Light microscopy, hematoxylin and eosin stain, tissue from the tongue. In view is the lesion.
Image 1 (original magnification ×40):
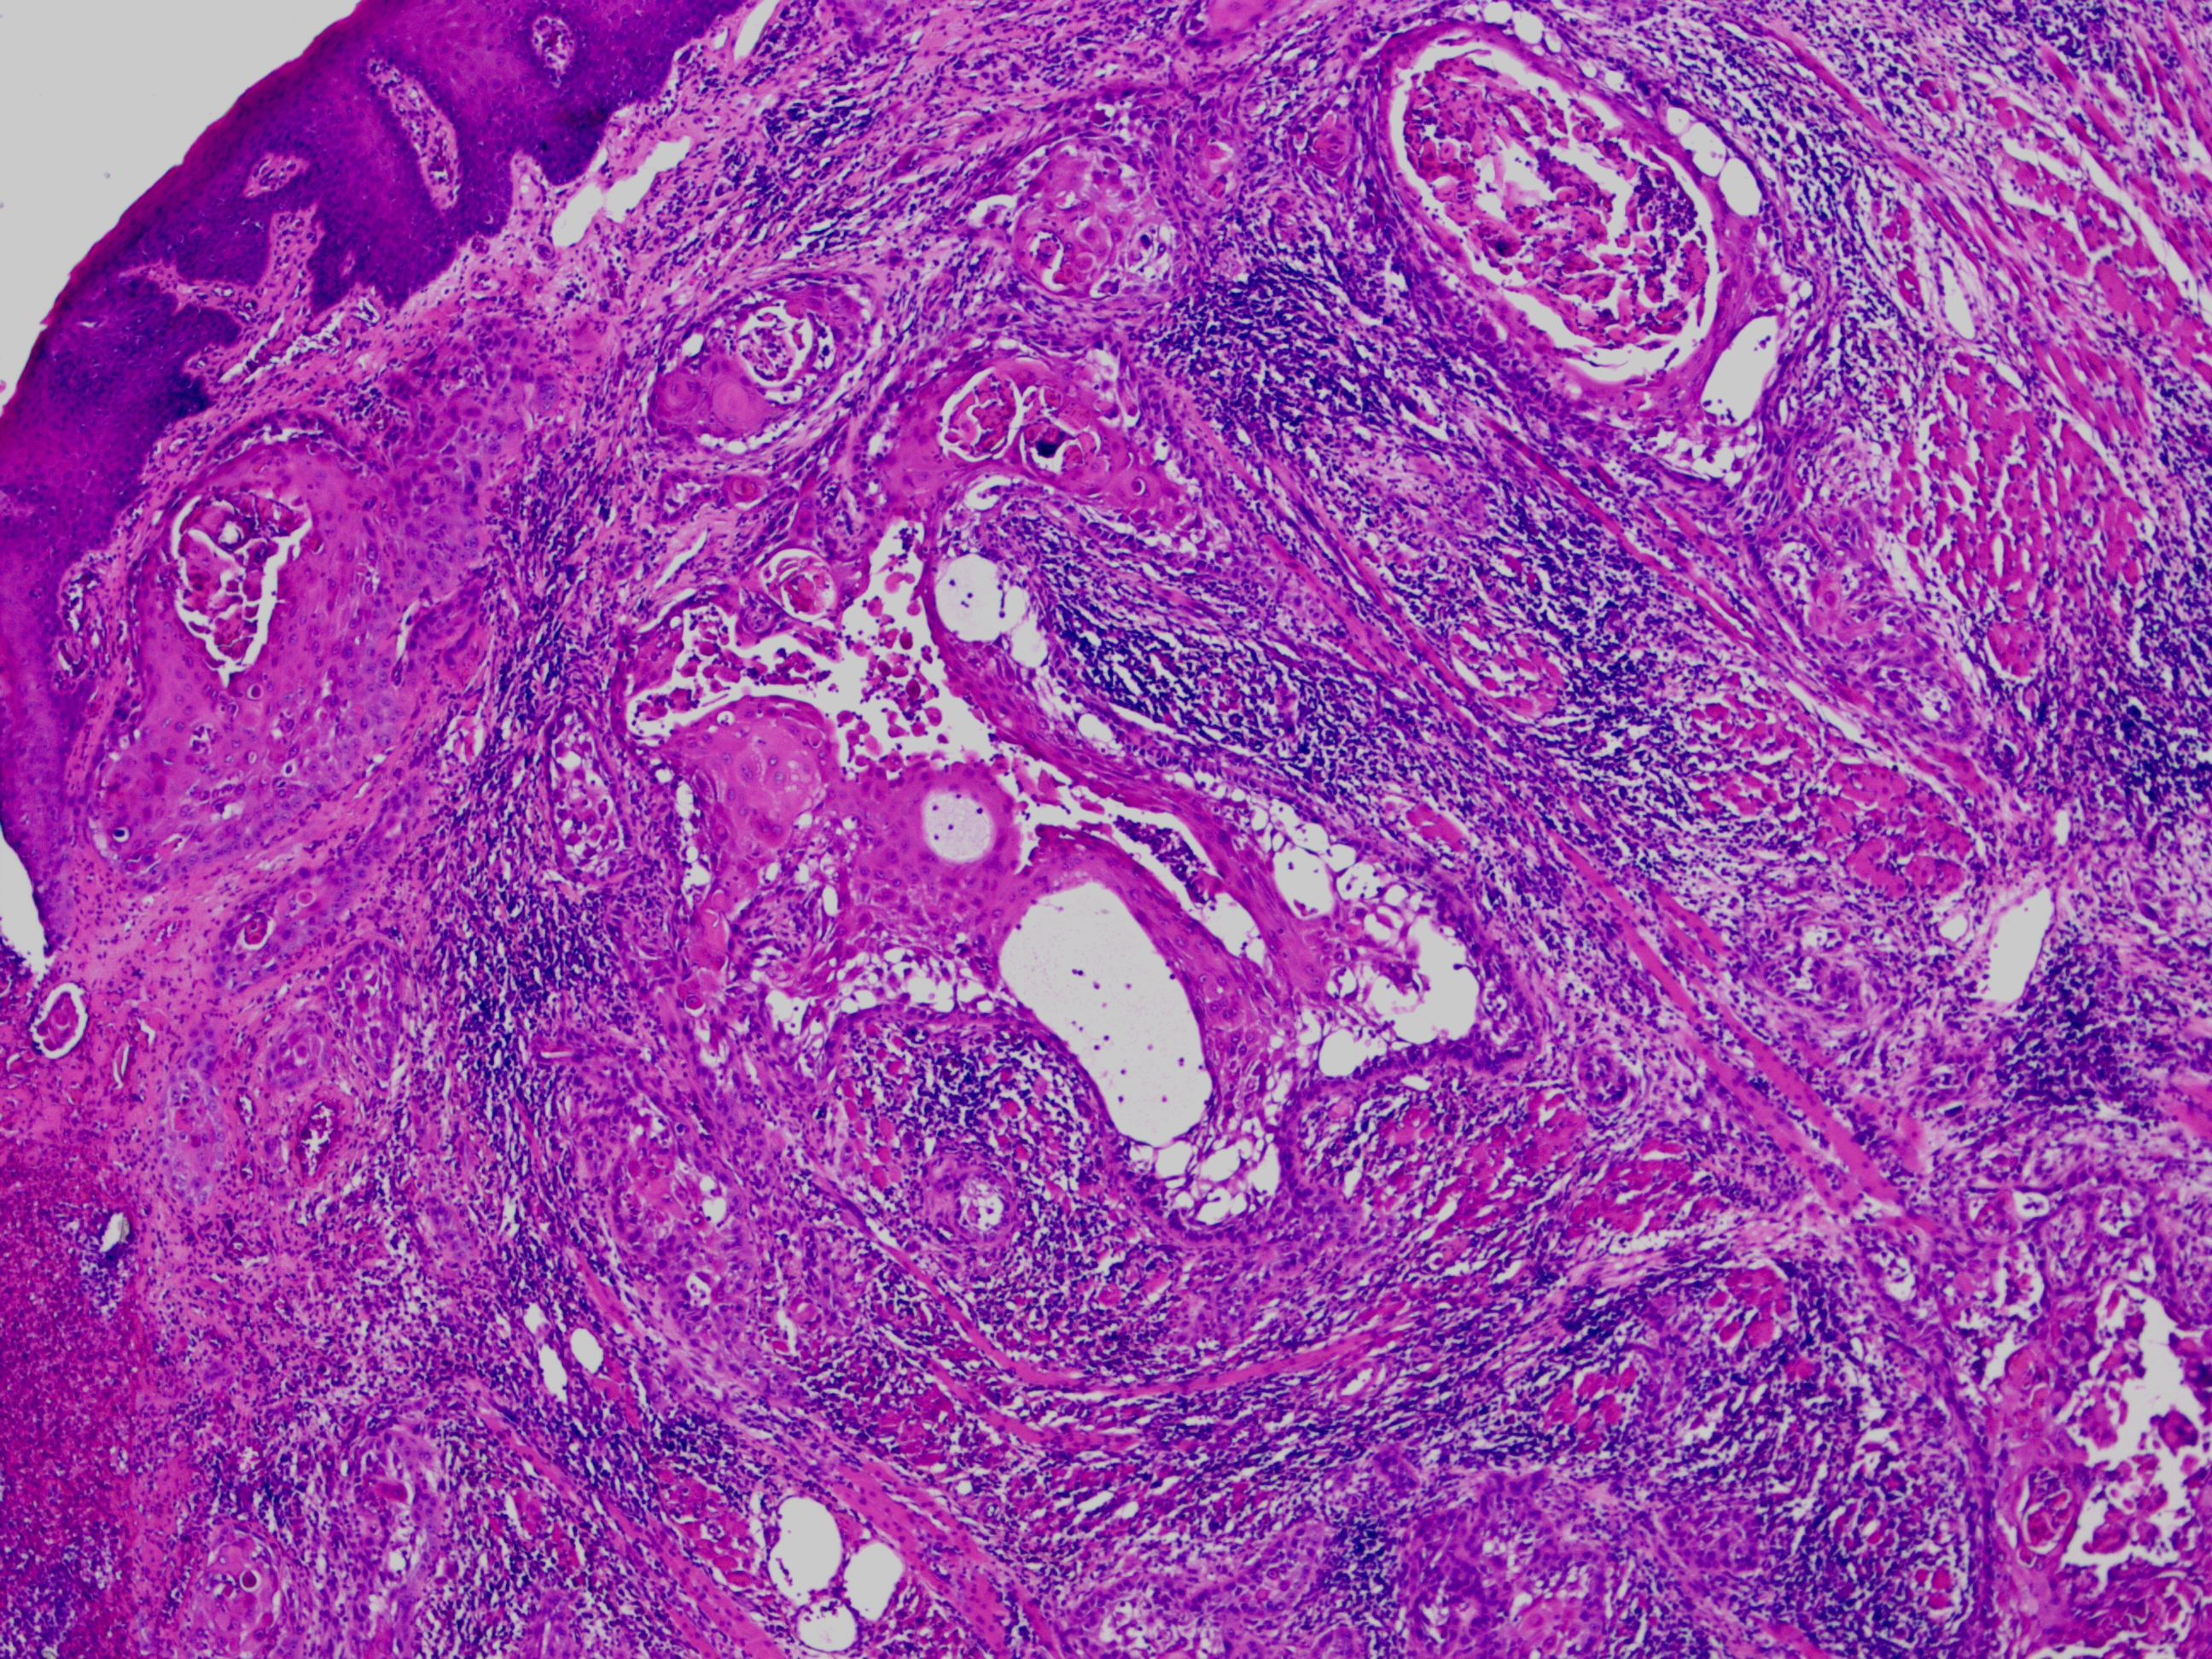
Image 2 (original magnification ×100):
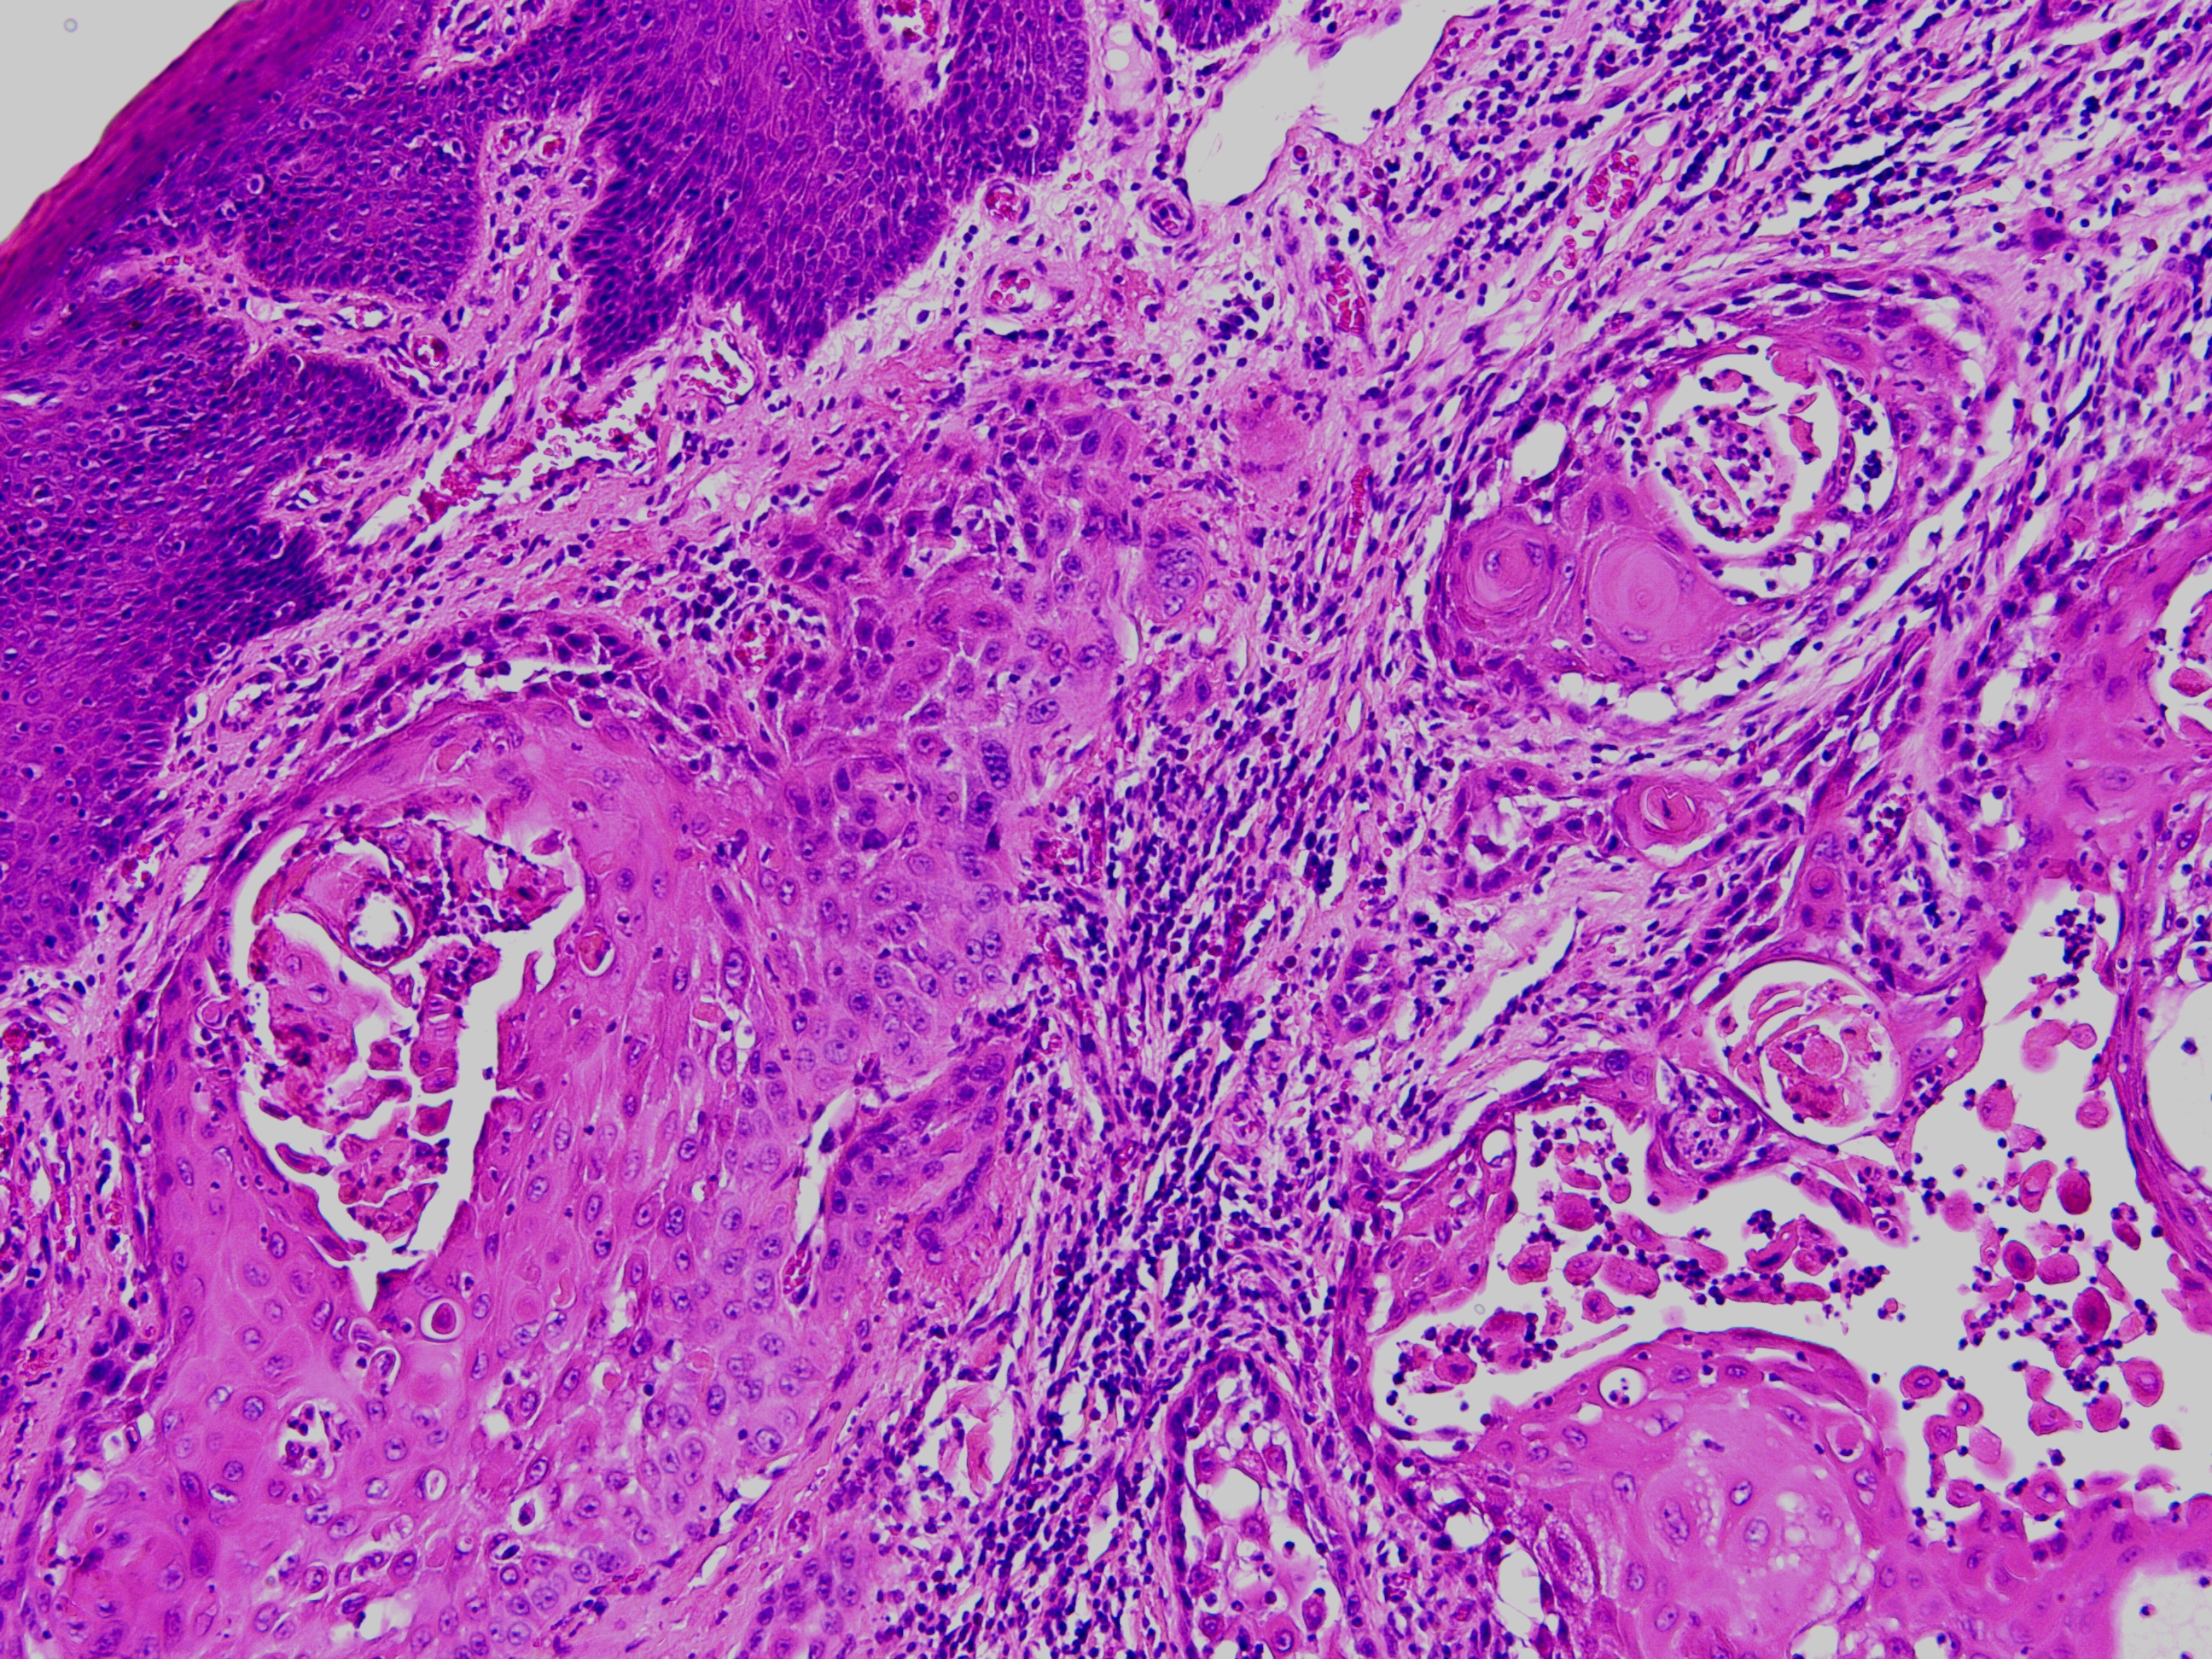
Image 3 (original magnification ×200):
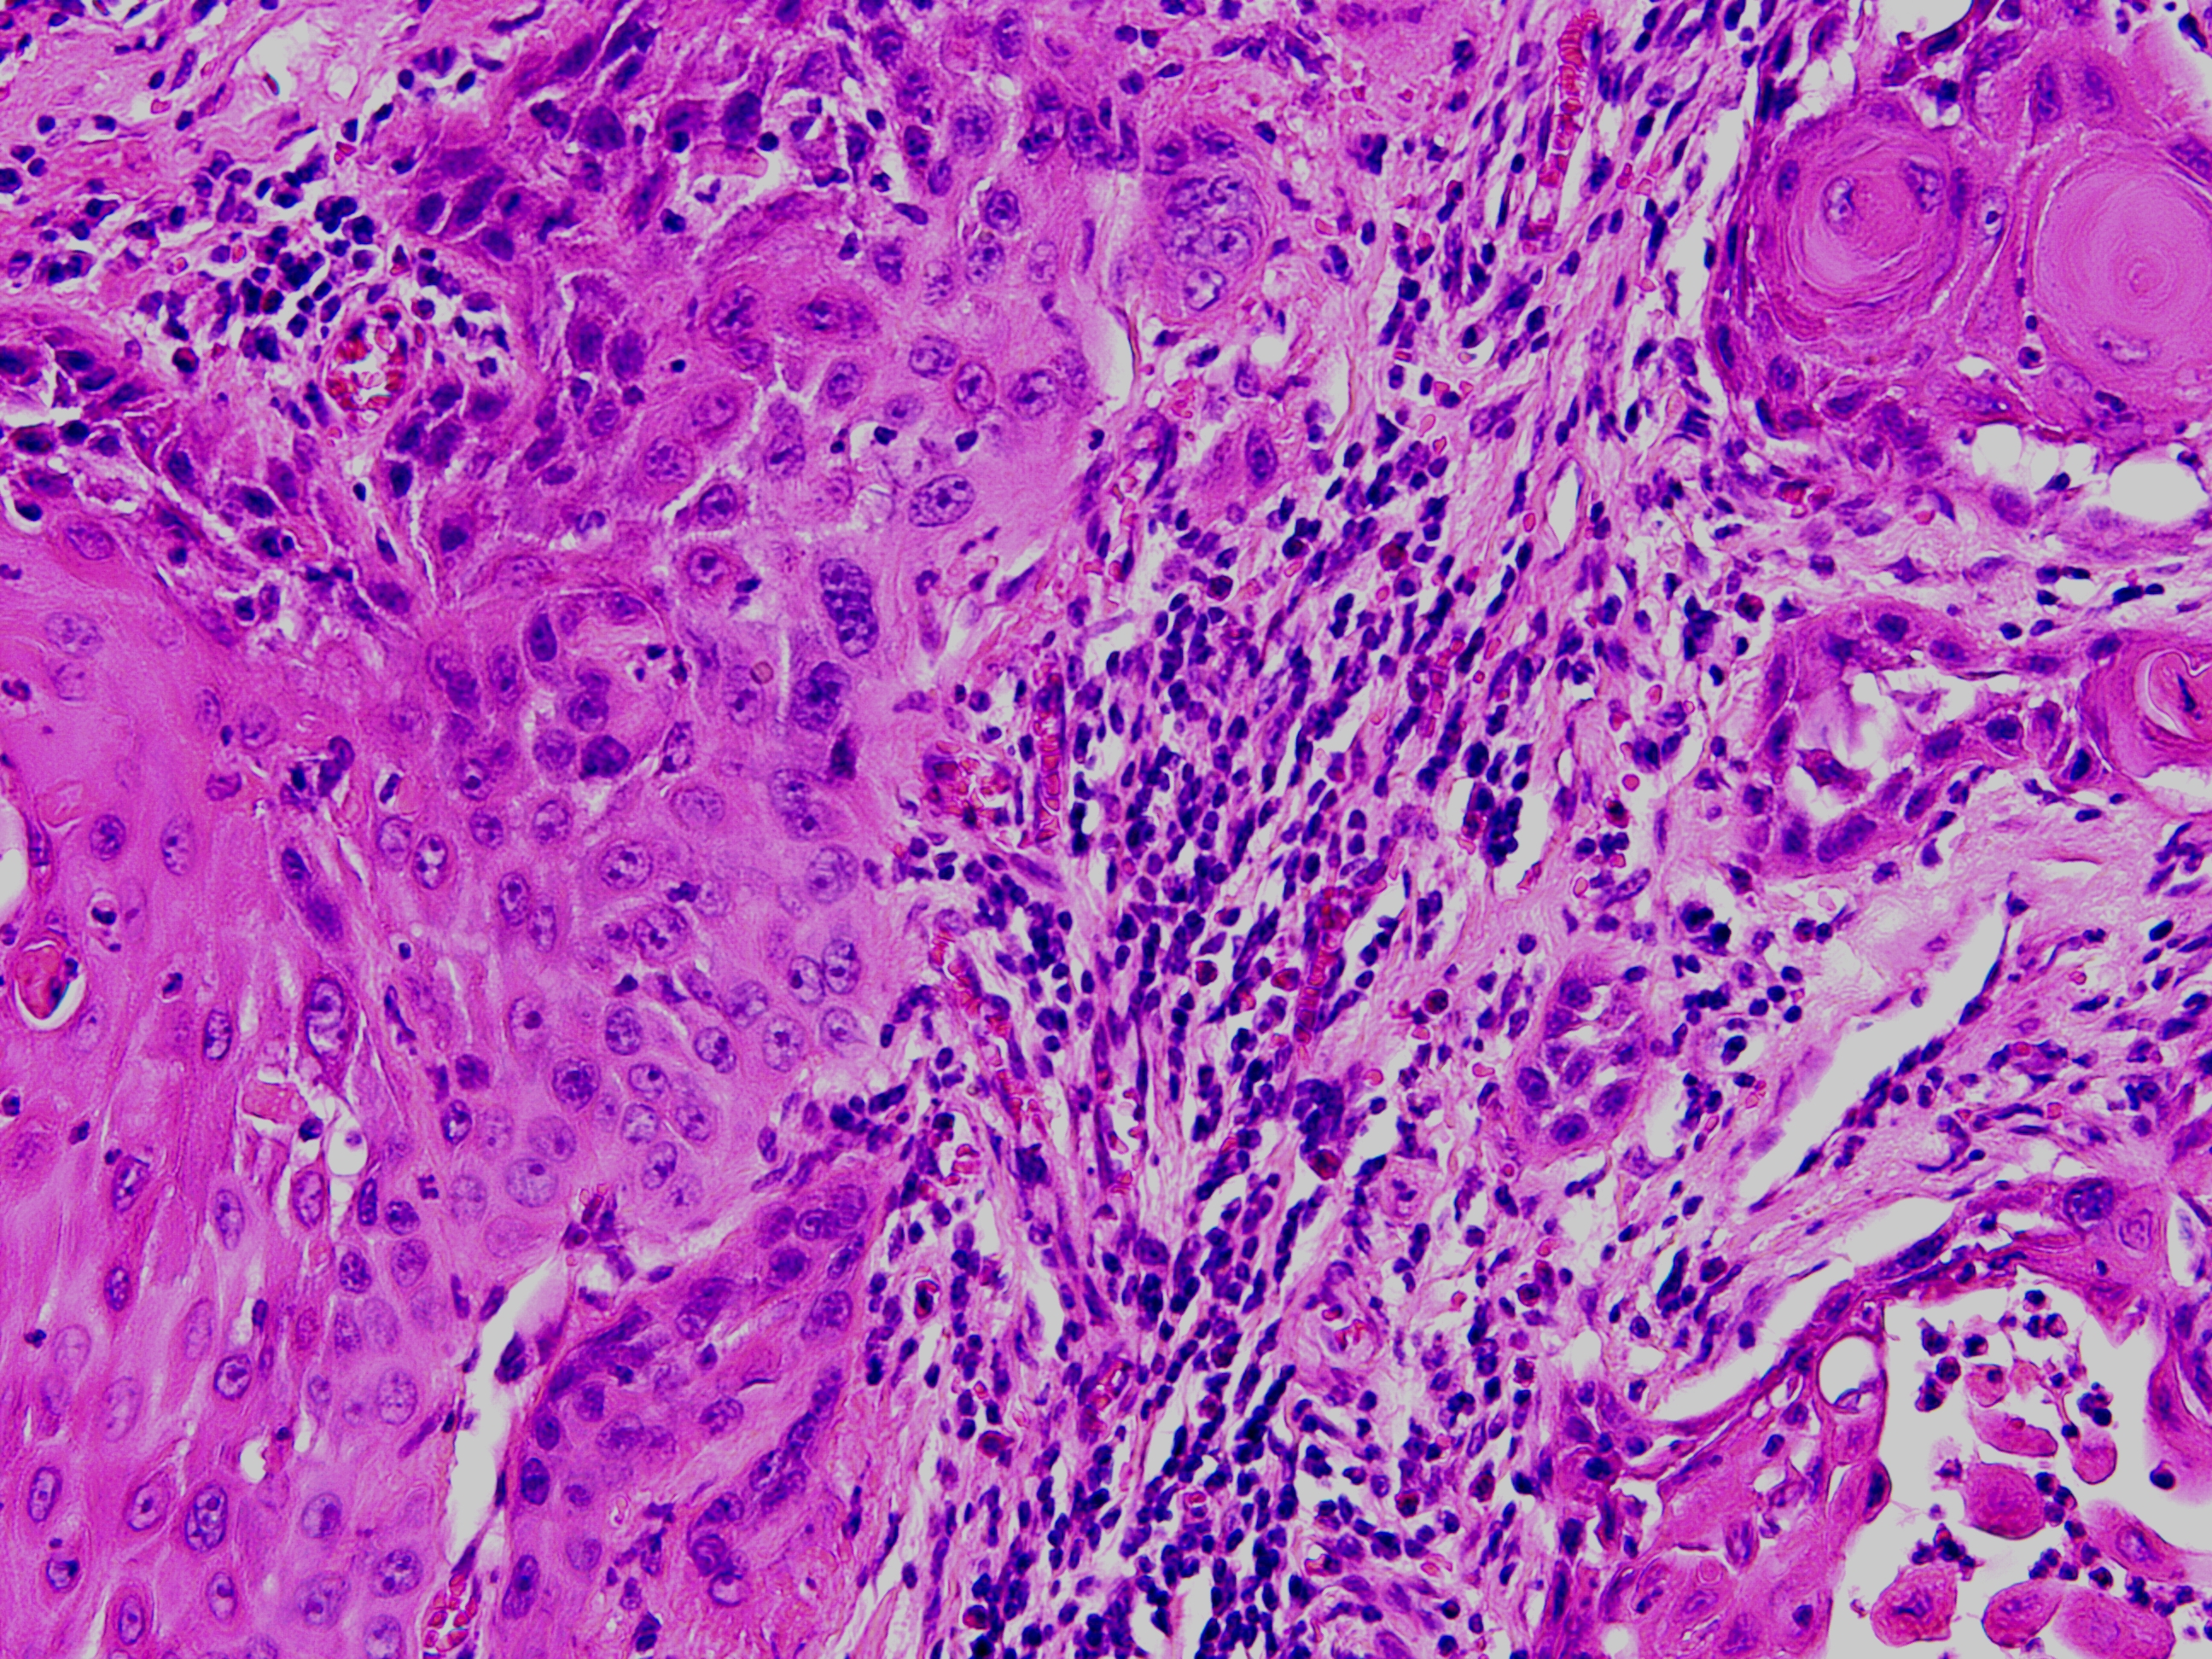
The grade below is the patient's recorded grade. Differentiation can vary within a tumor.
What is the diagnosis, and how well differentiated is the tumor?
Squamous cell carcinoma (SCC), well differentiated.